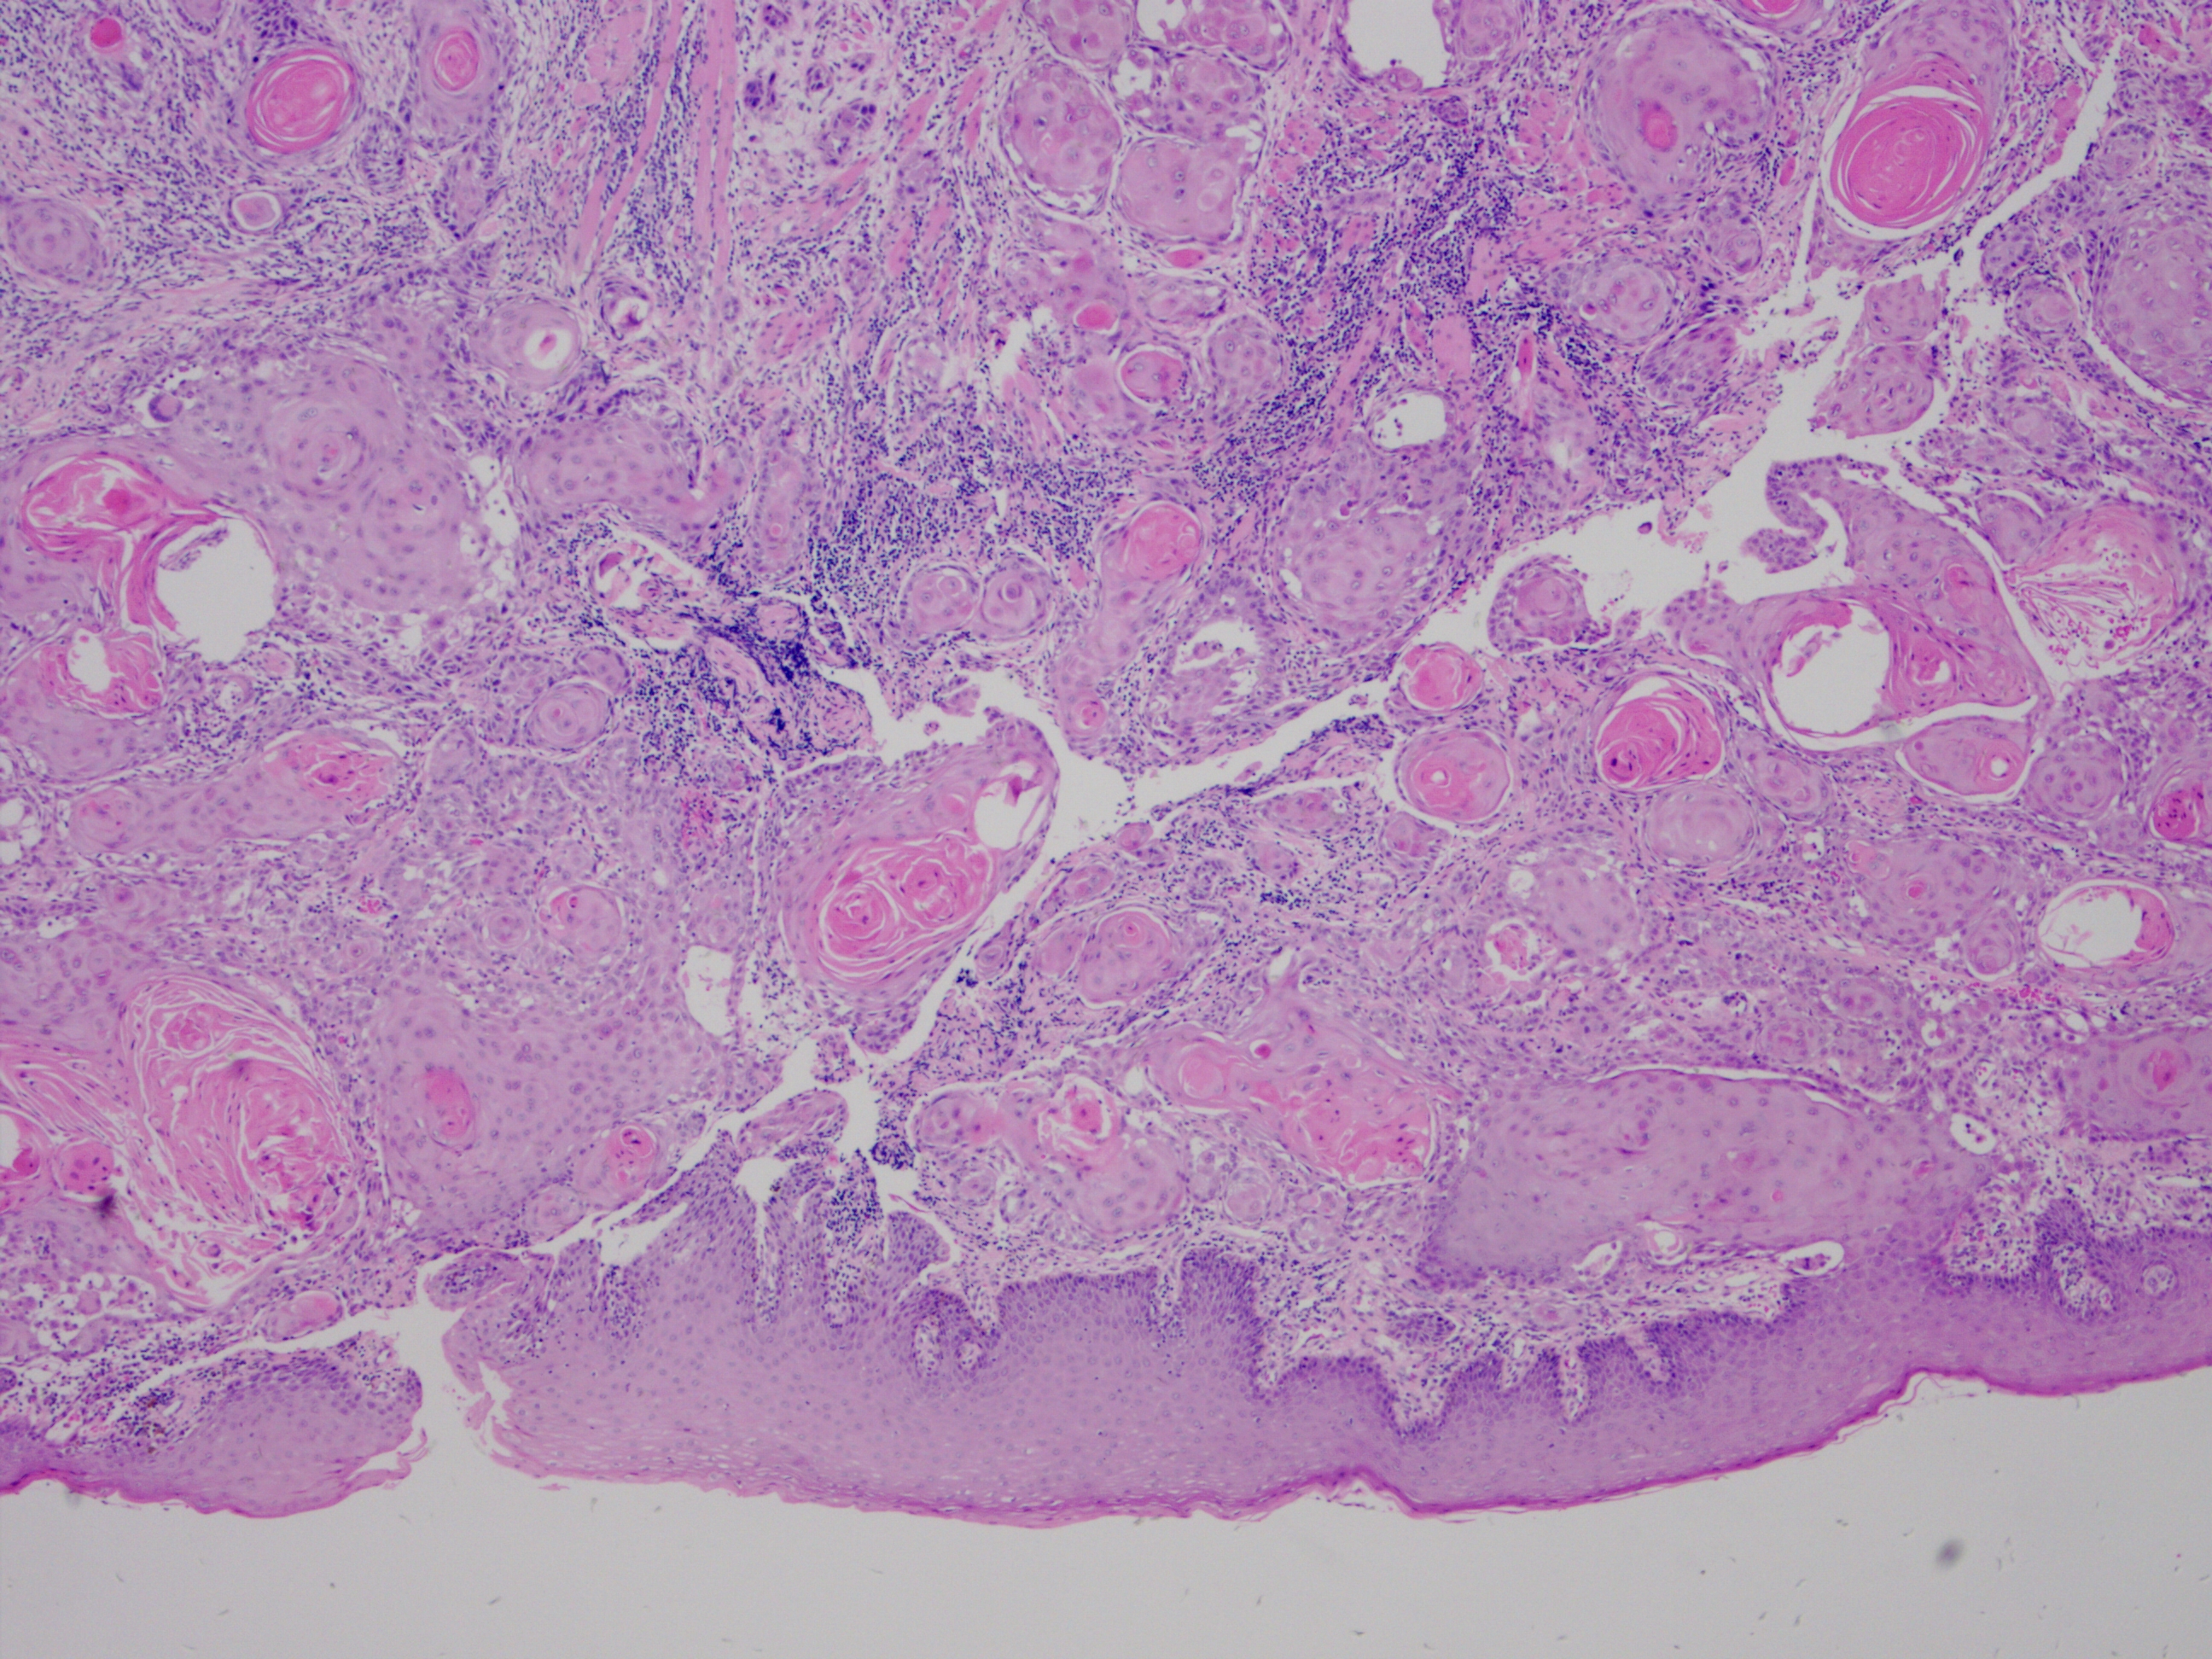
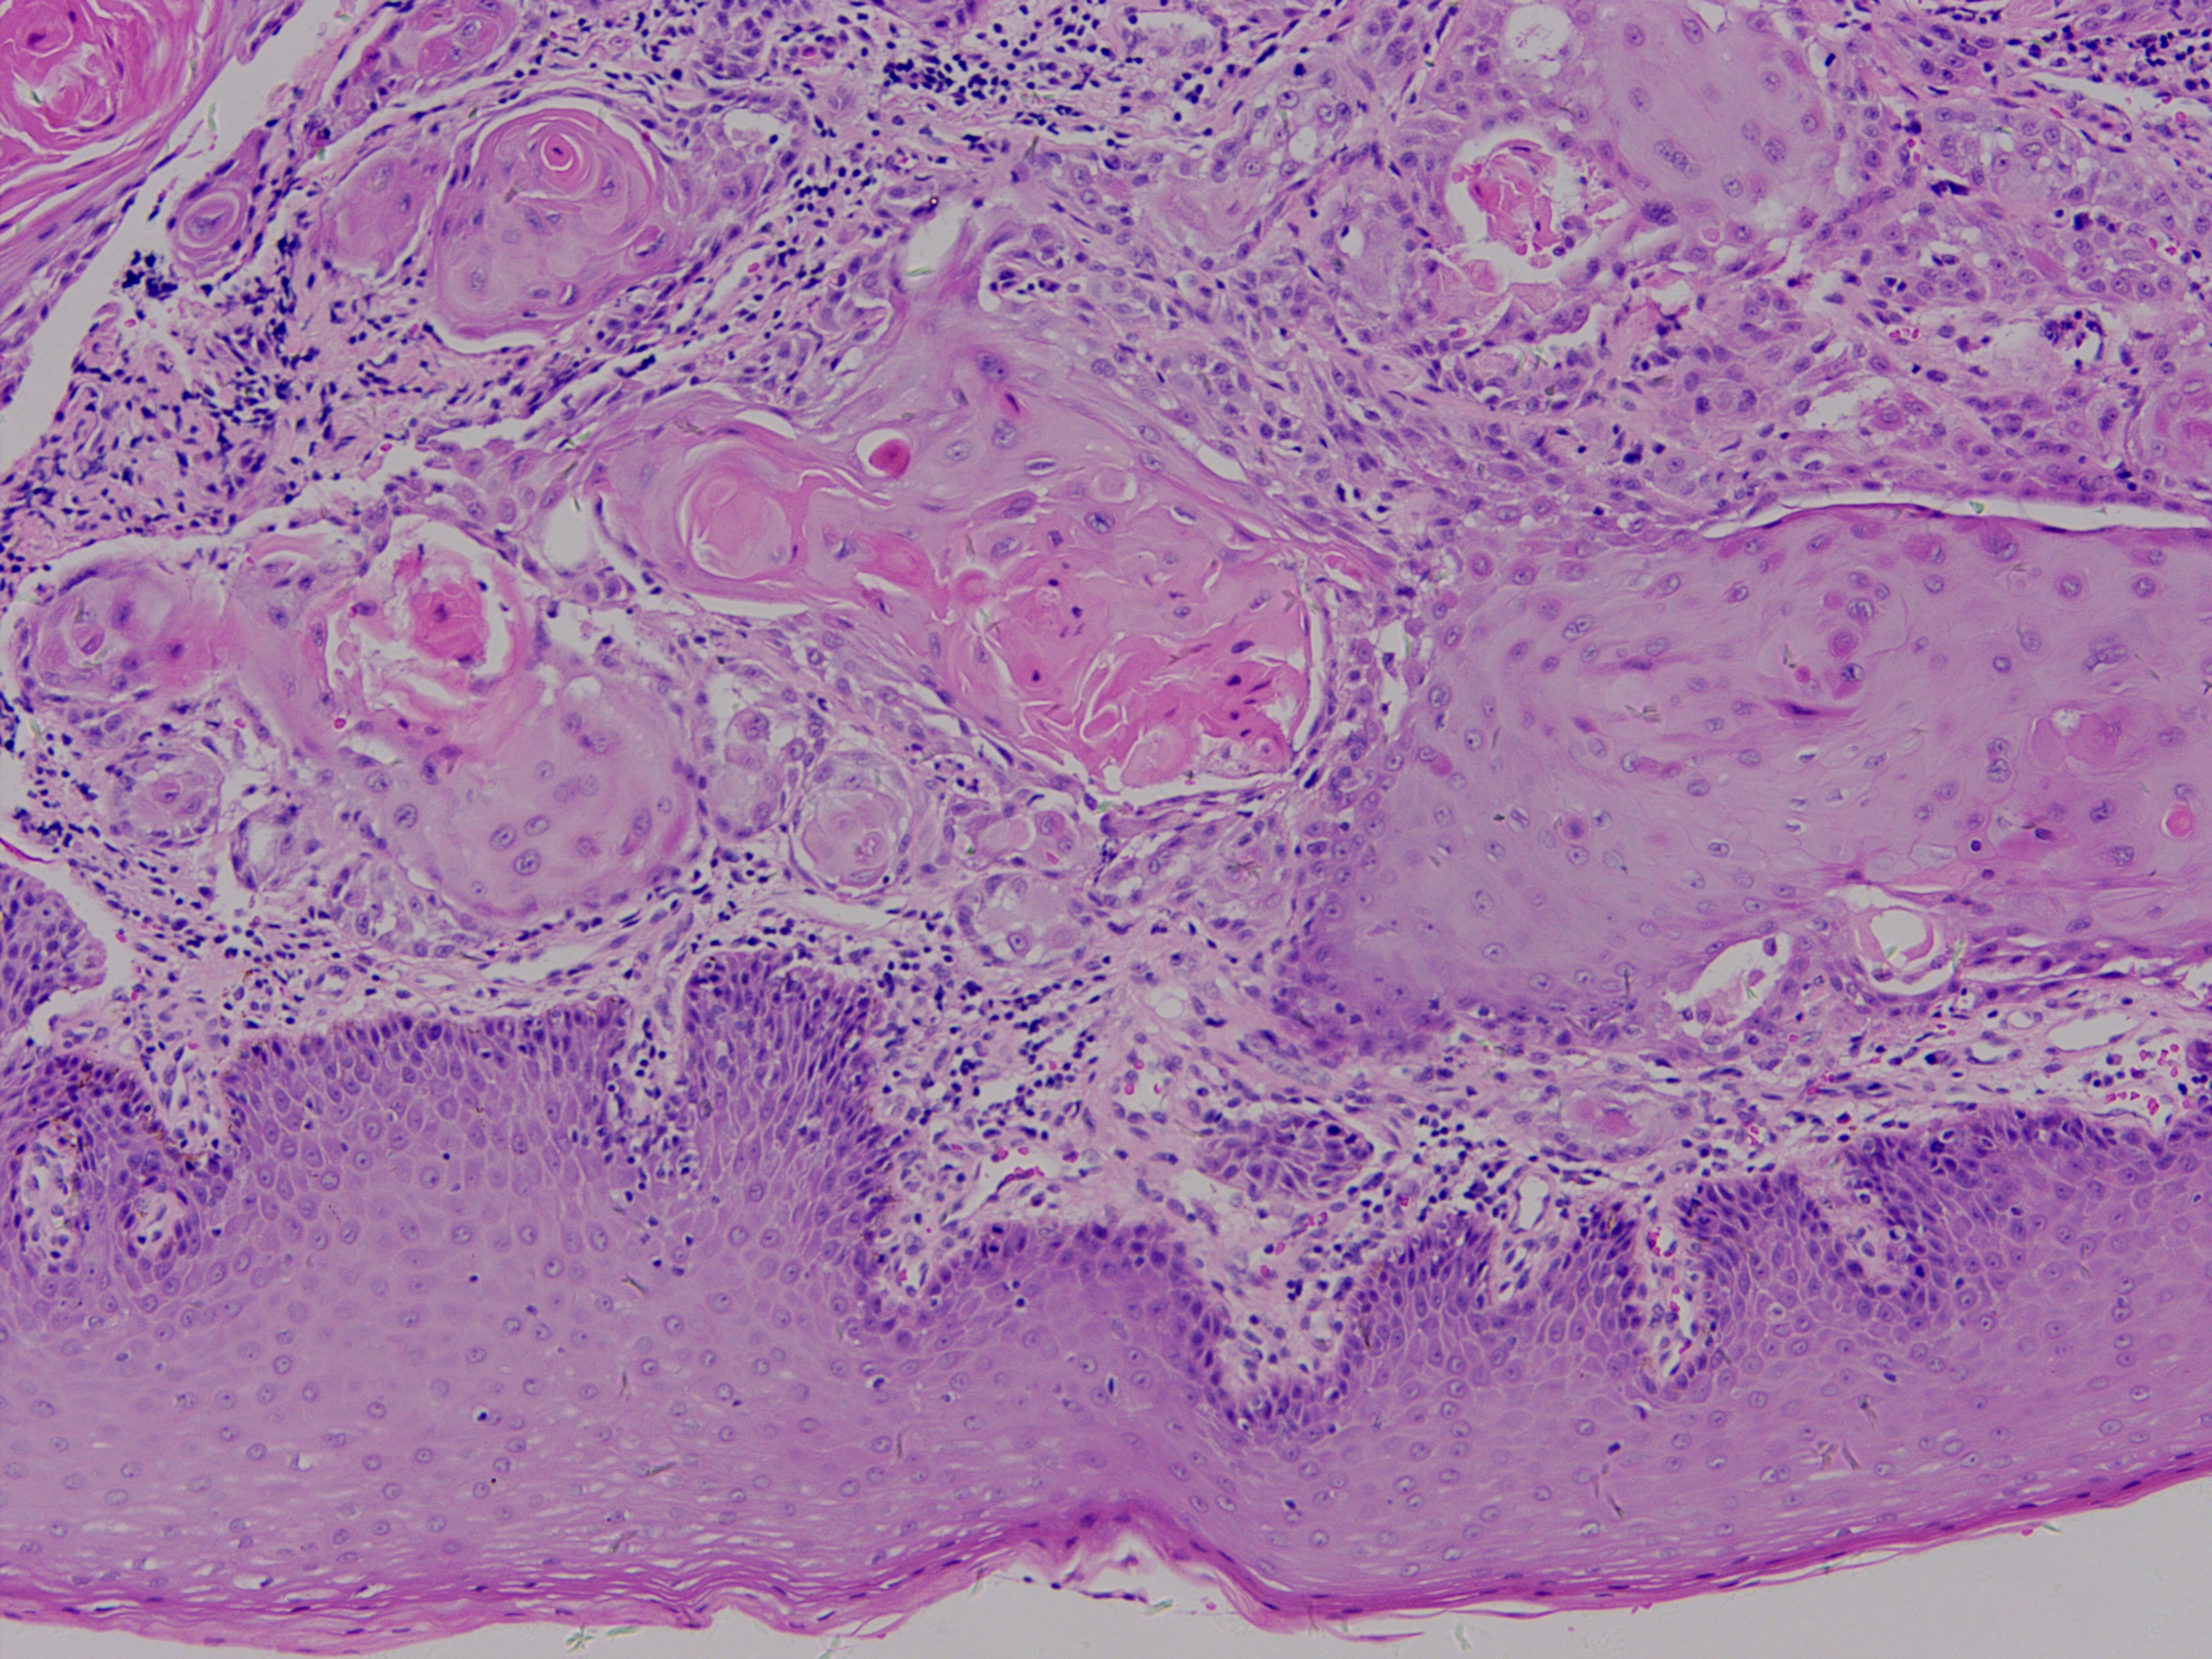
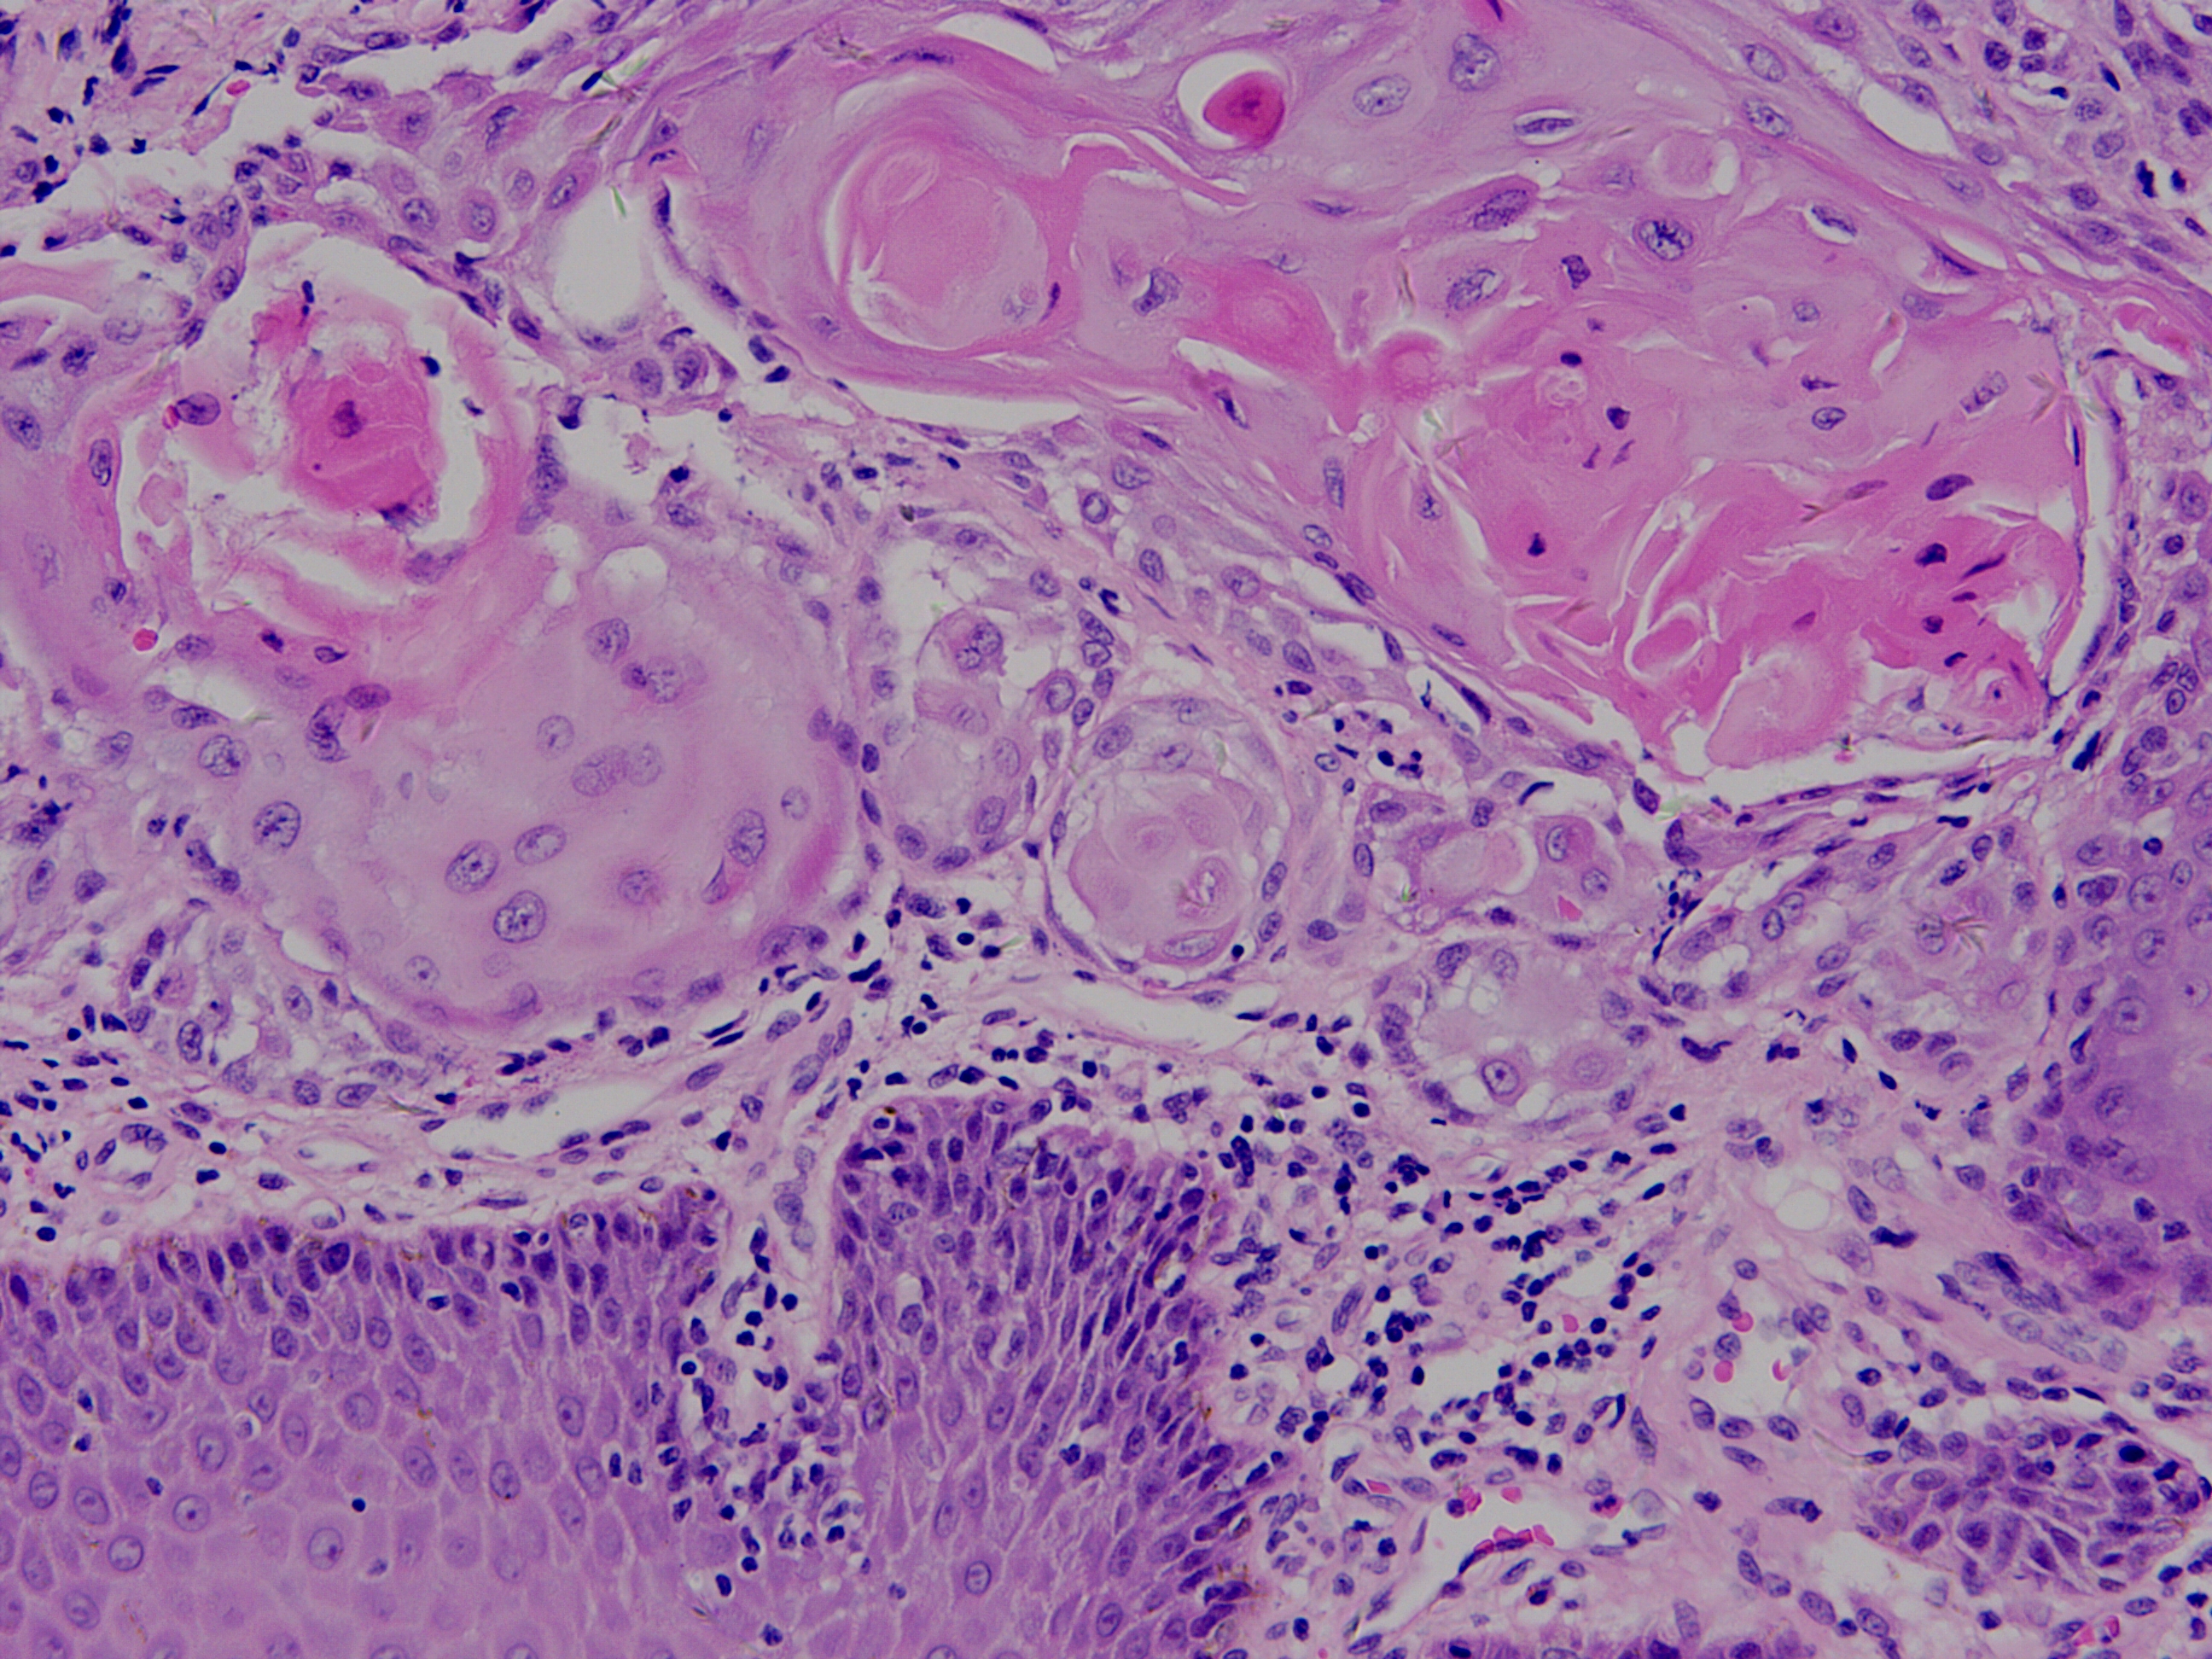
H&E-stained tissue from a patient who had surgery for a lesion of the tongue. The photos show the lesion at original magnifications of x40, x100 and x200, in that order.
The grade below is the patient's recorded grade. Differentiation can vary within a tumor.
Diagnosis: squamous cell carcinoma
Tumor differentiation: moderately differentiated